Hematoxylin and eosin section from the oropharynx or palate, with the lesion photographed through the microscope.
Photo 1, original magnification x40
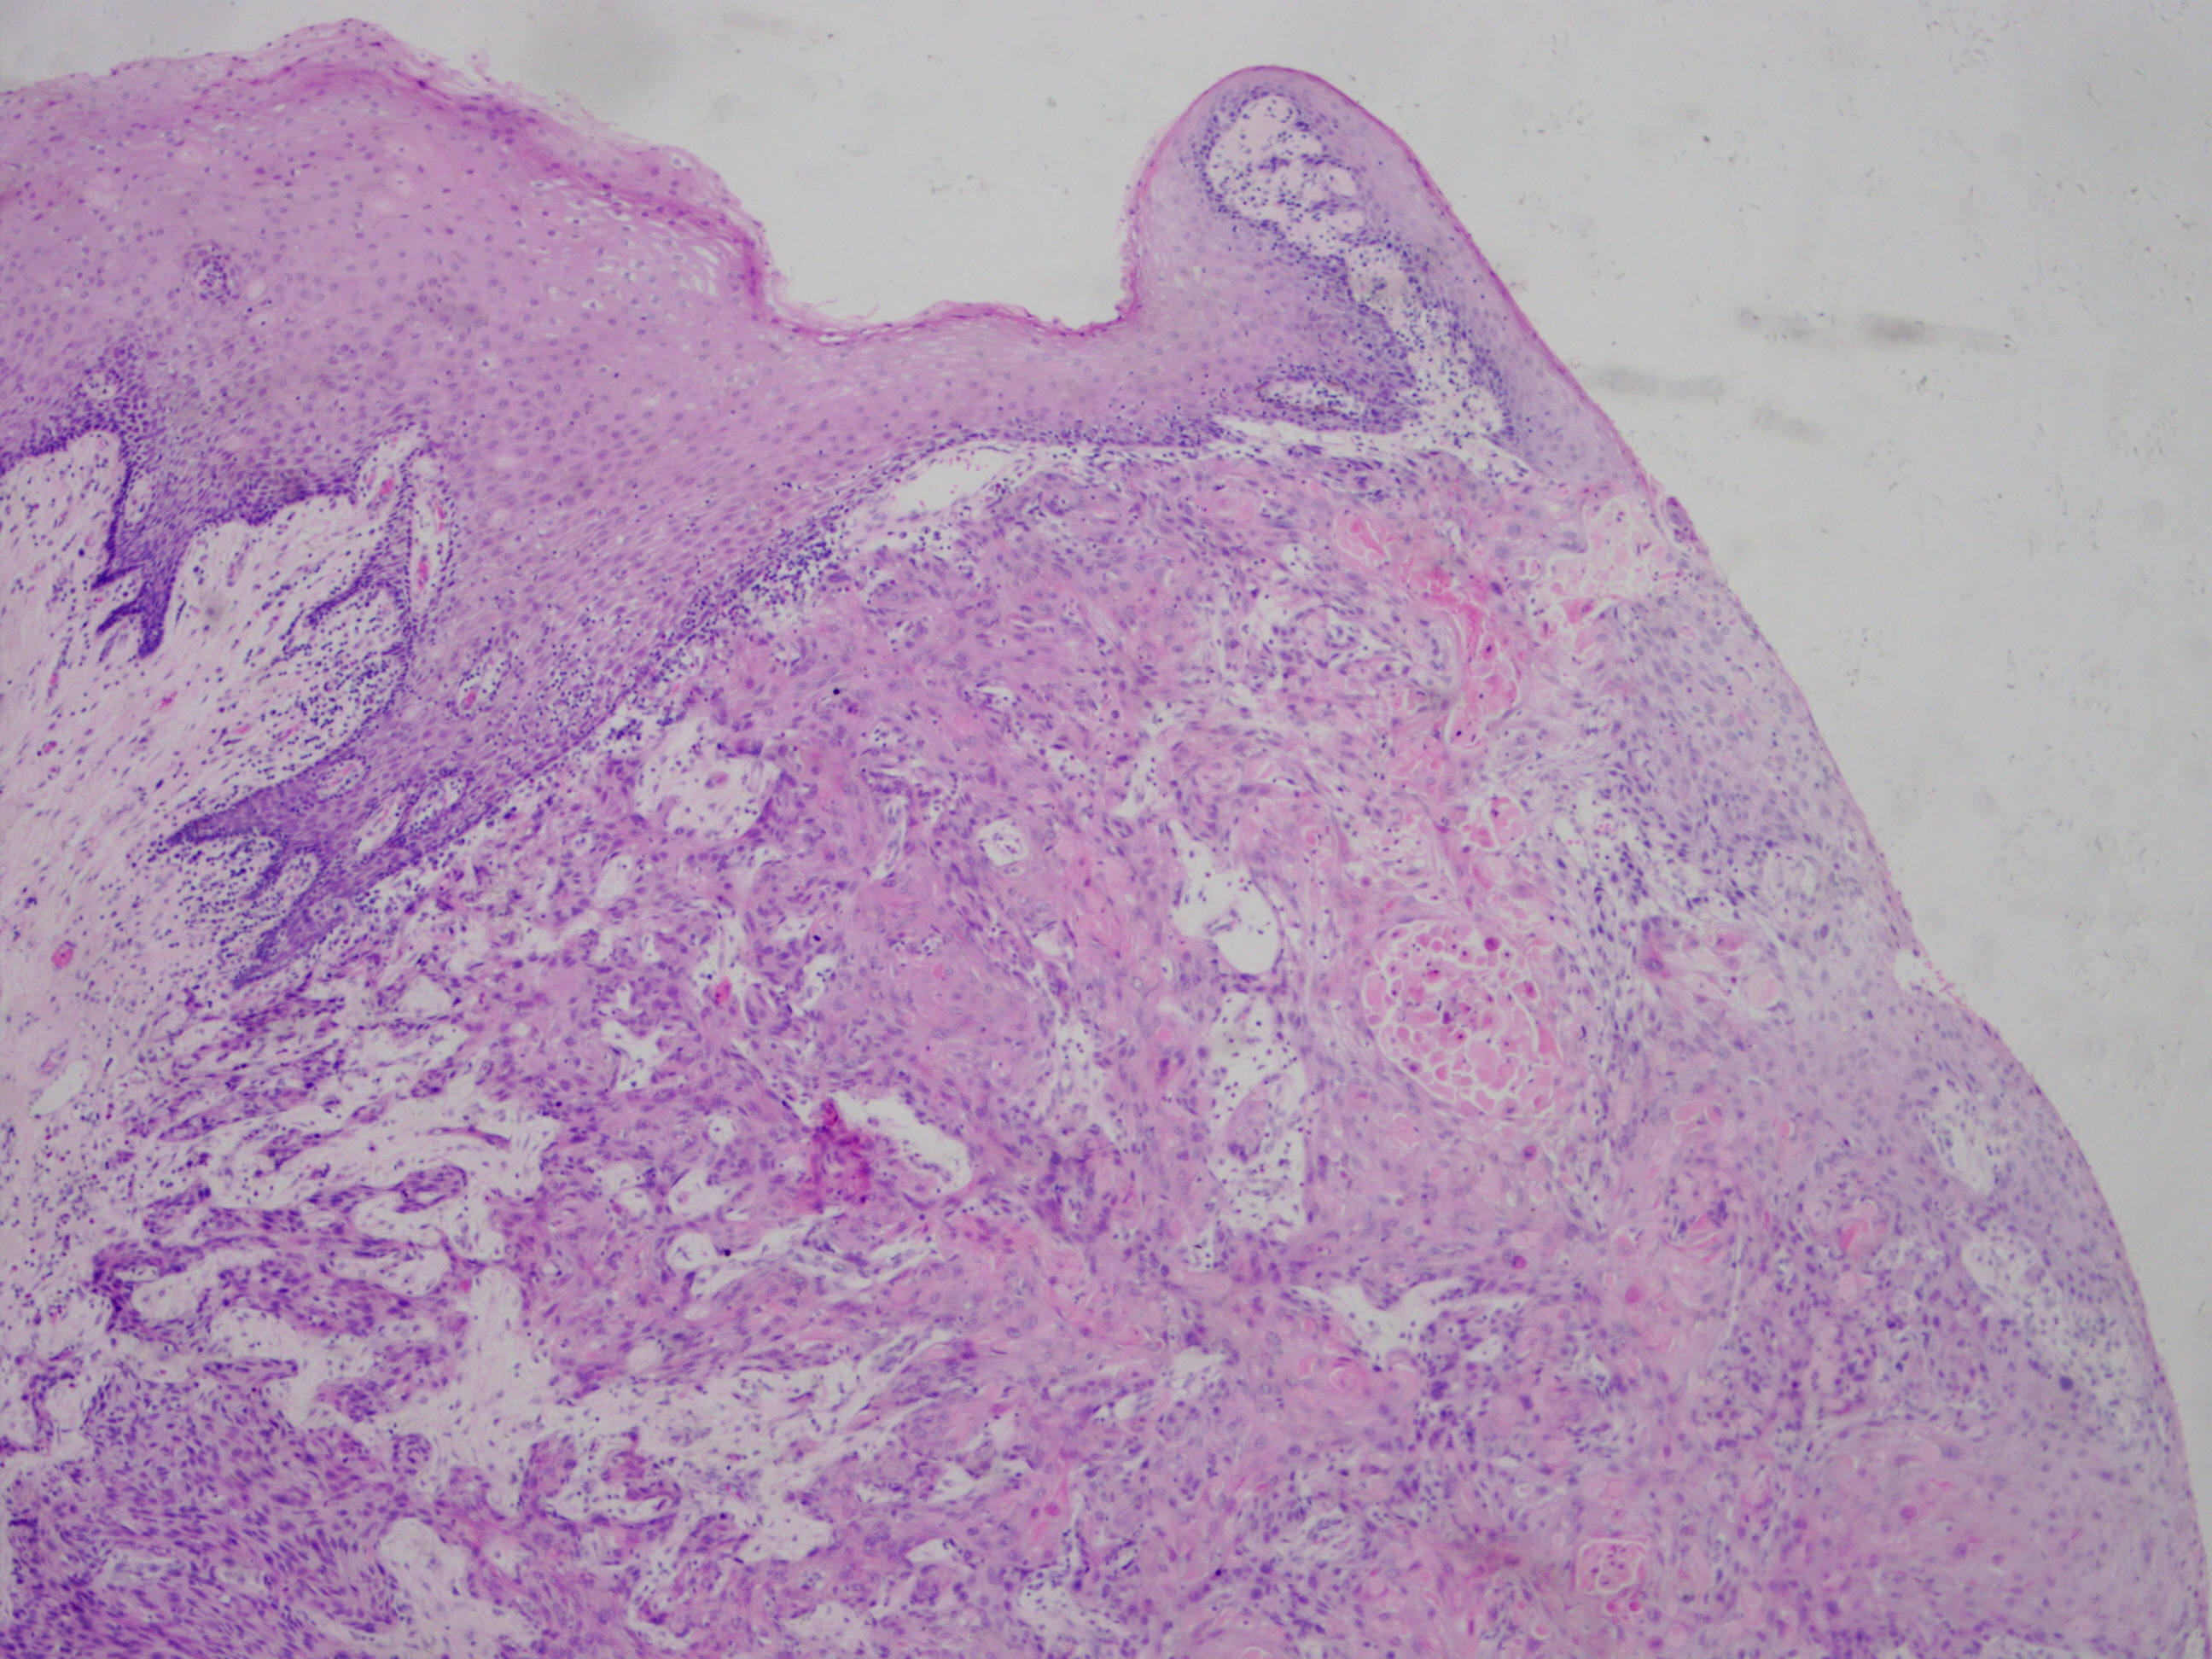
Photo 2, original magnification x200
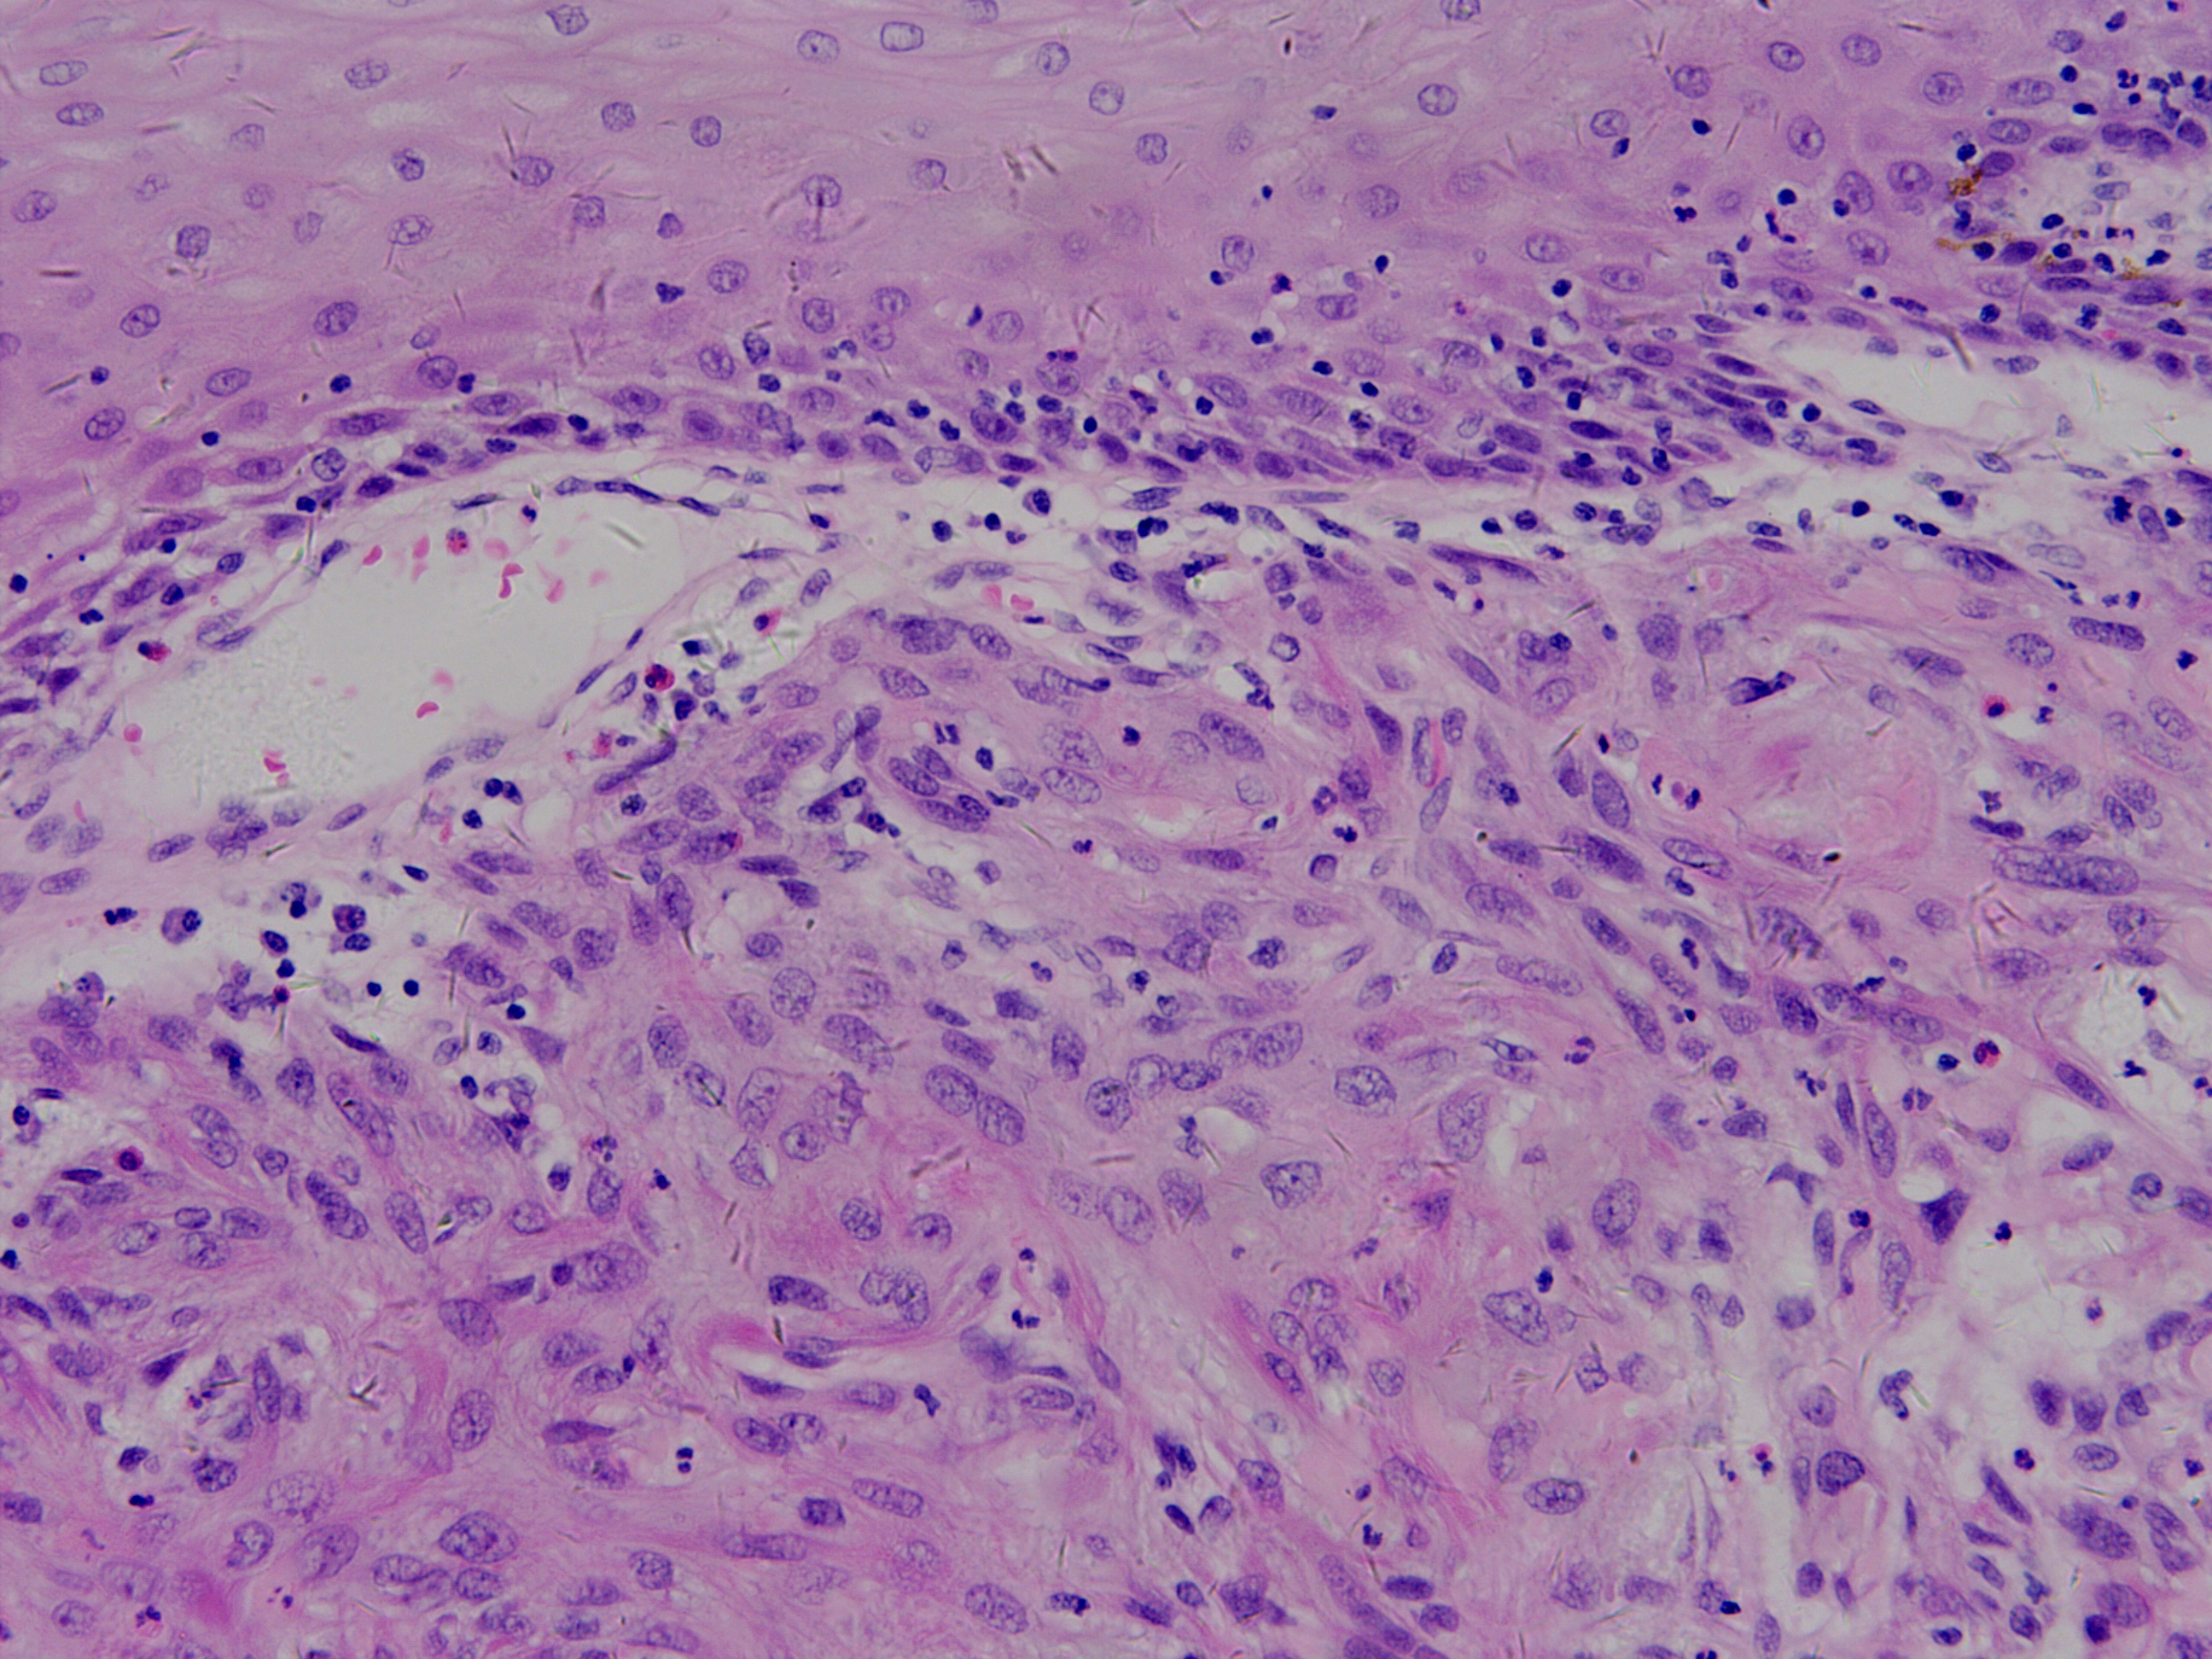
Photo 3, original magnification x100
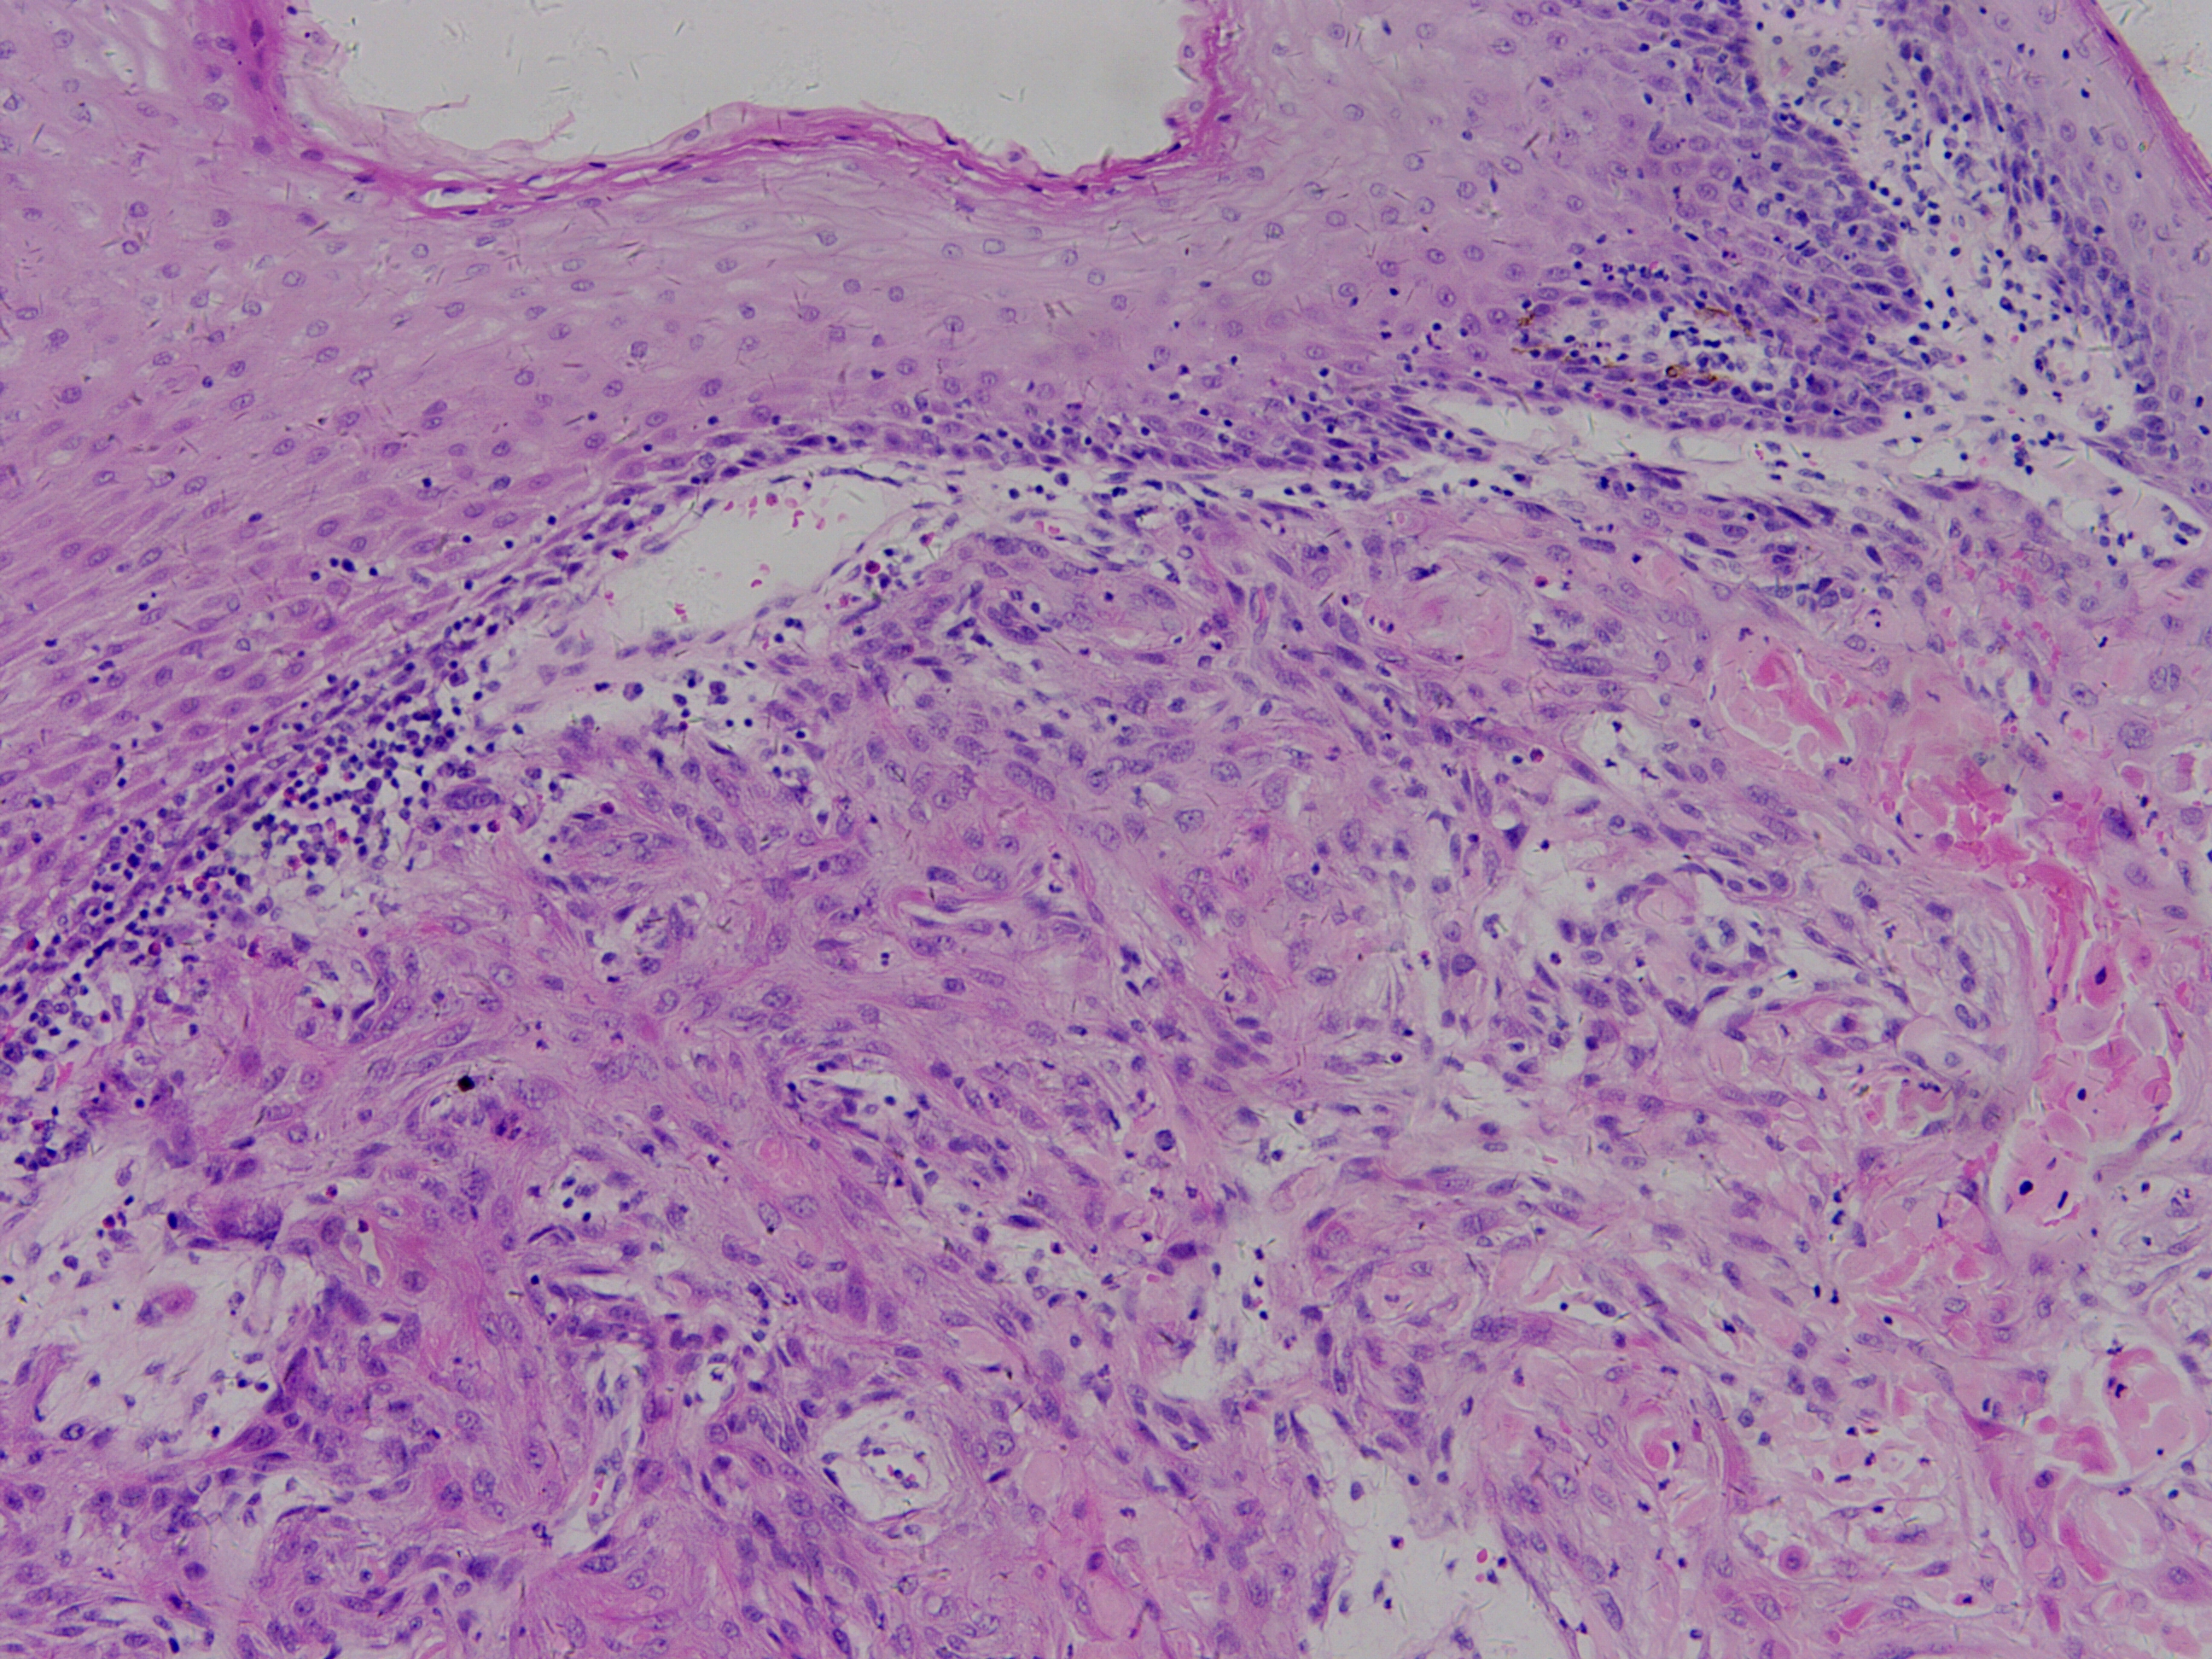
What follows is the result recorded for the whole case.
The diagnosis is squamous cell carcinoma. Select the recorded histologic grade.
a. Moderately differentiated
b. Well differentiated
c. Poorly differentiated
Answer: a. Moderately differentiated.